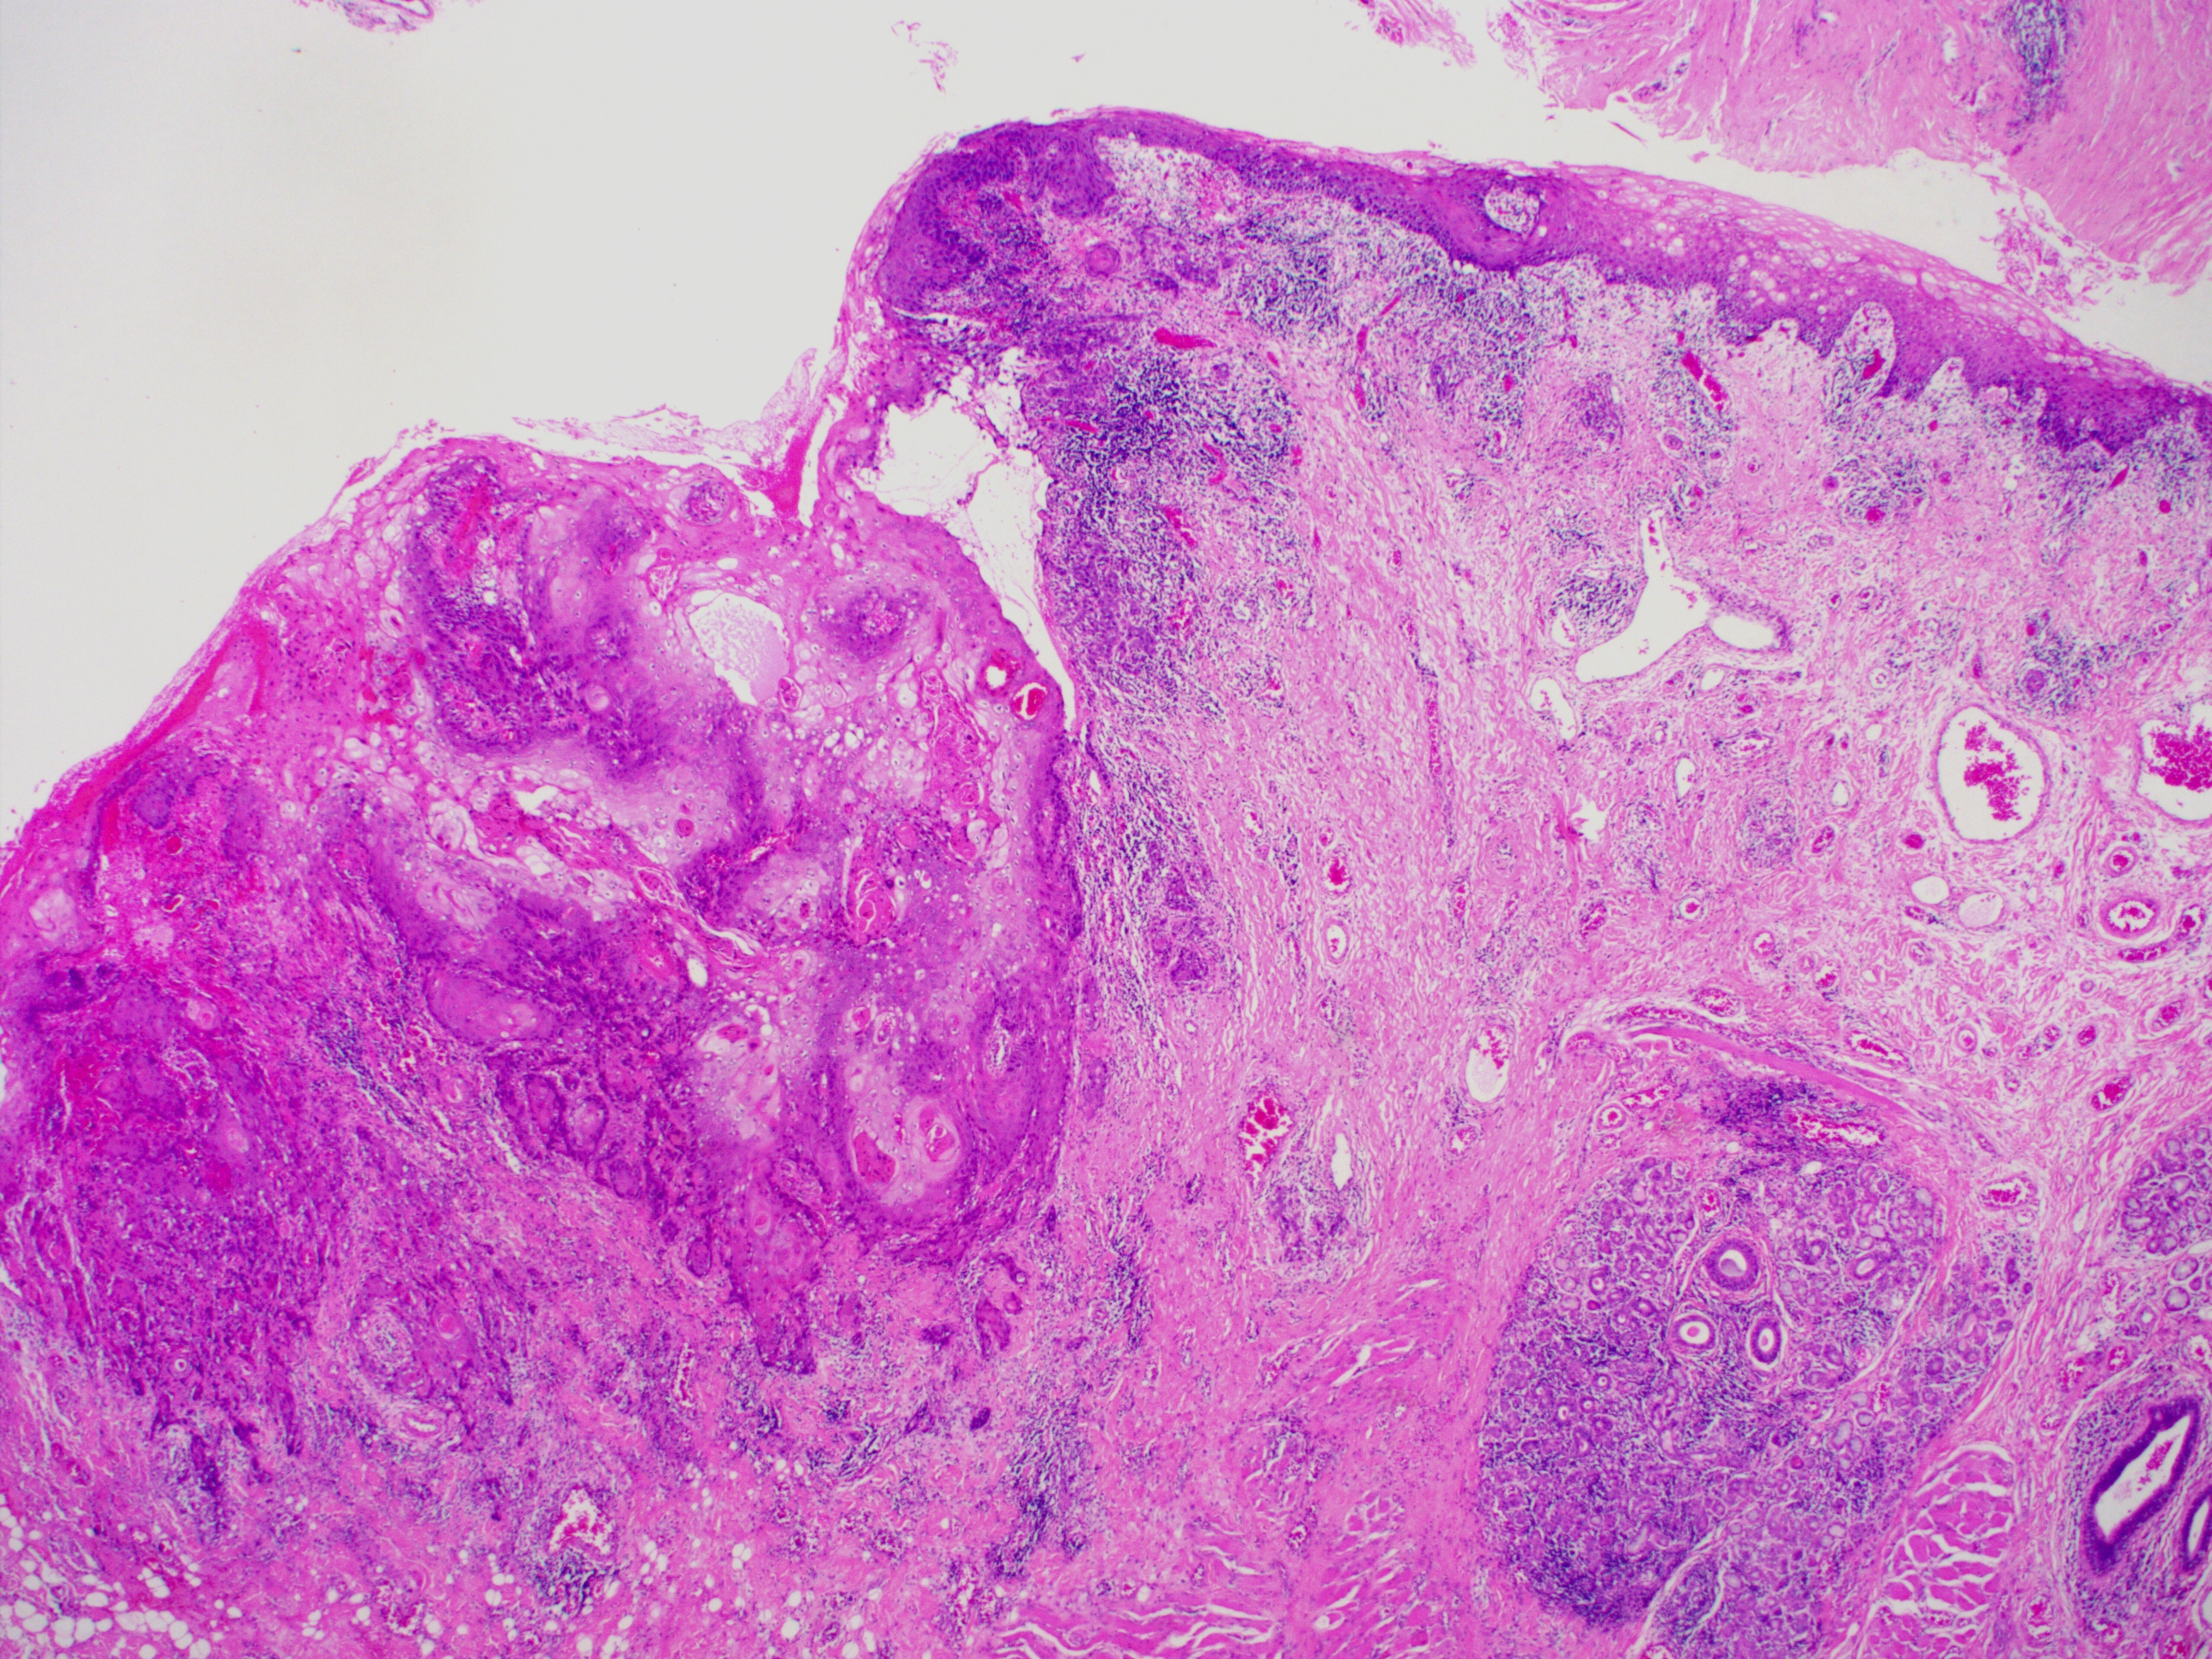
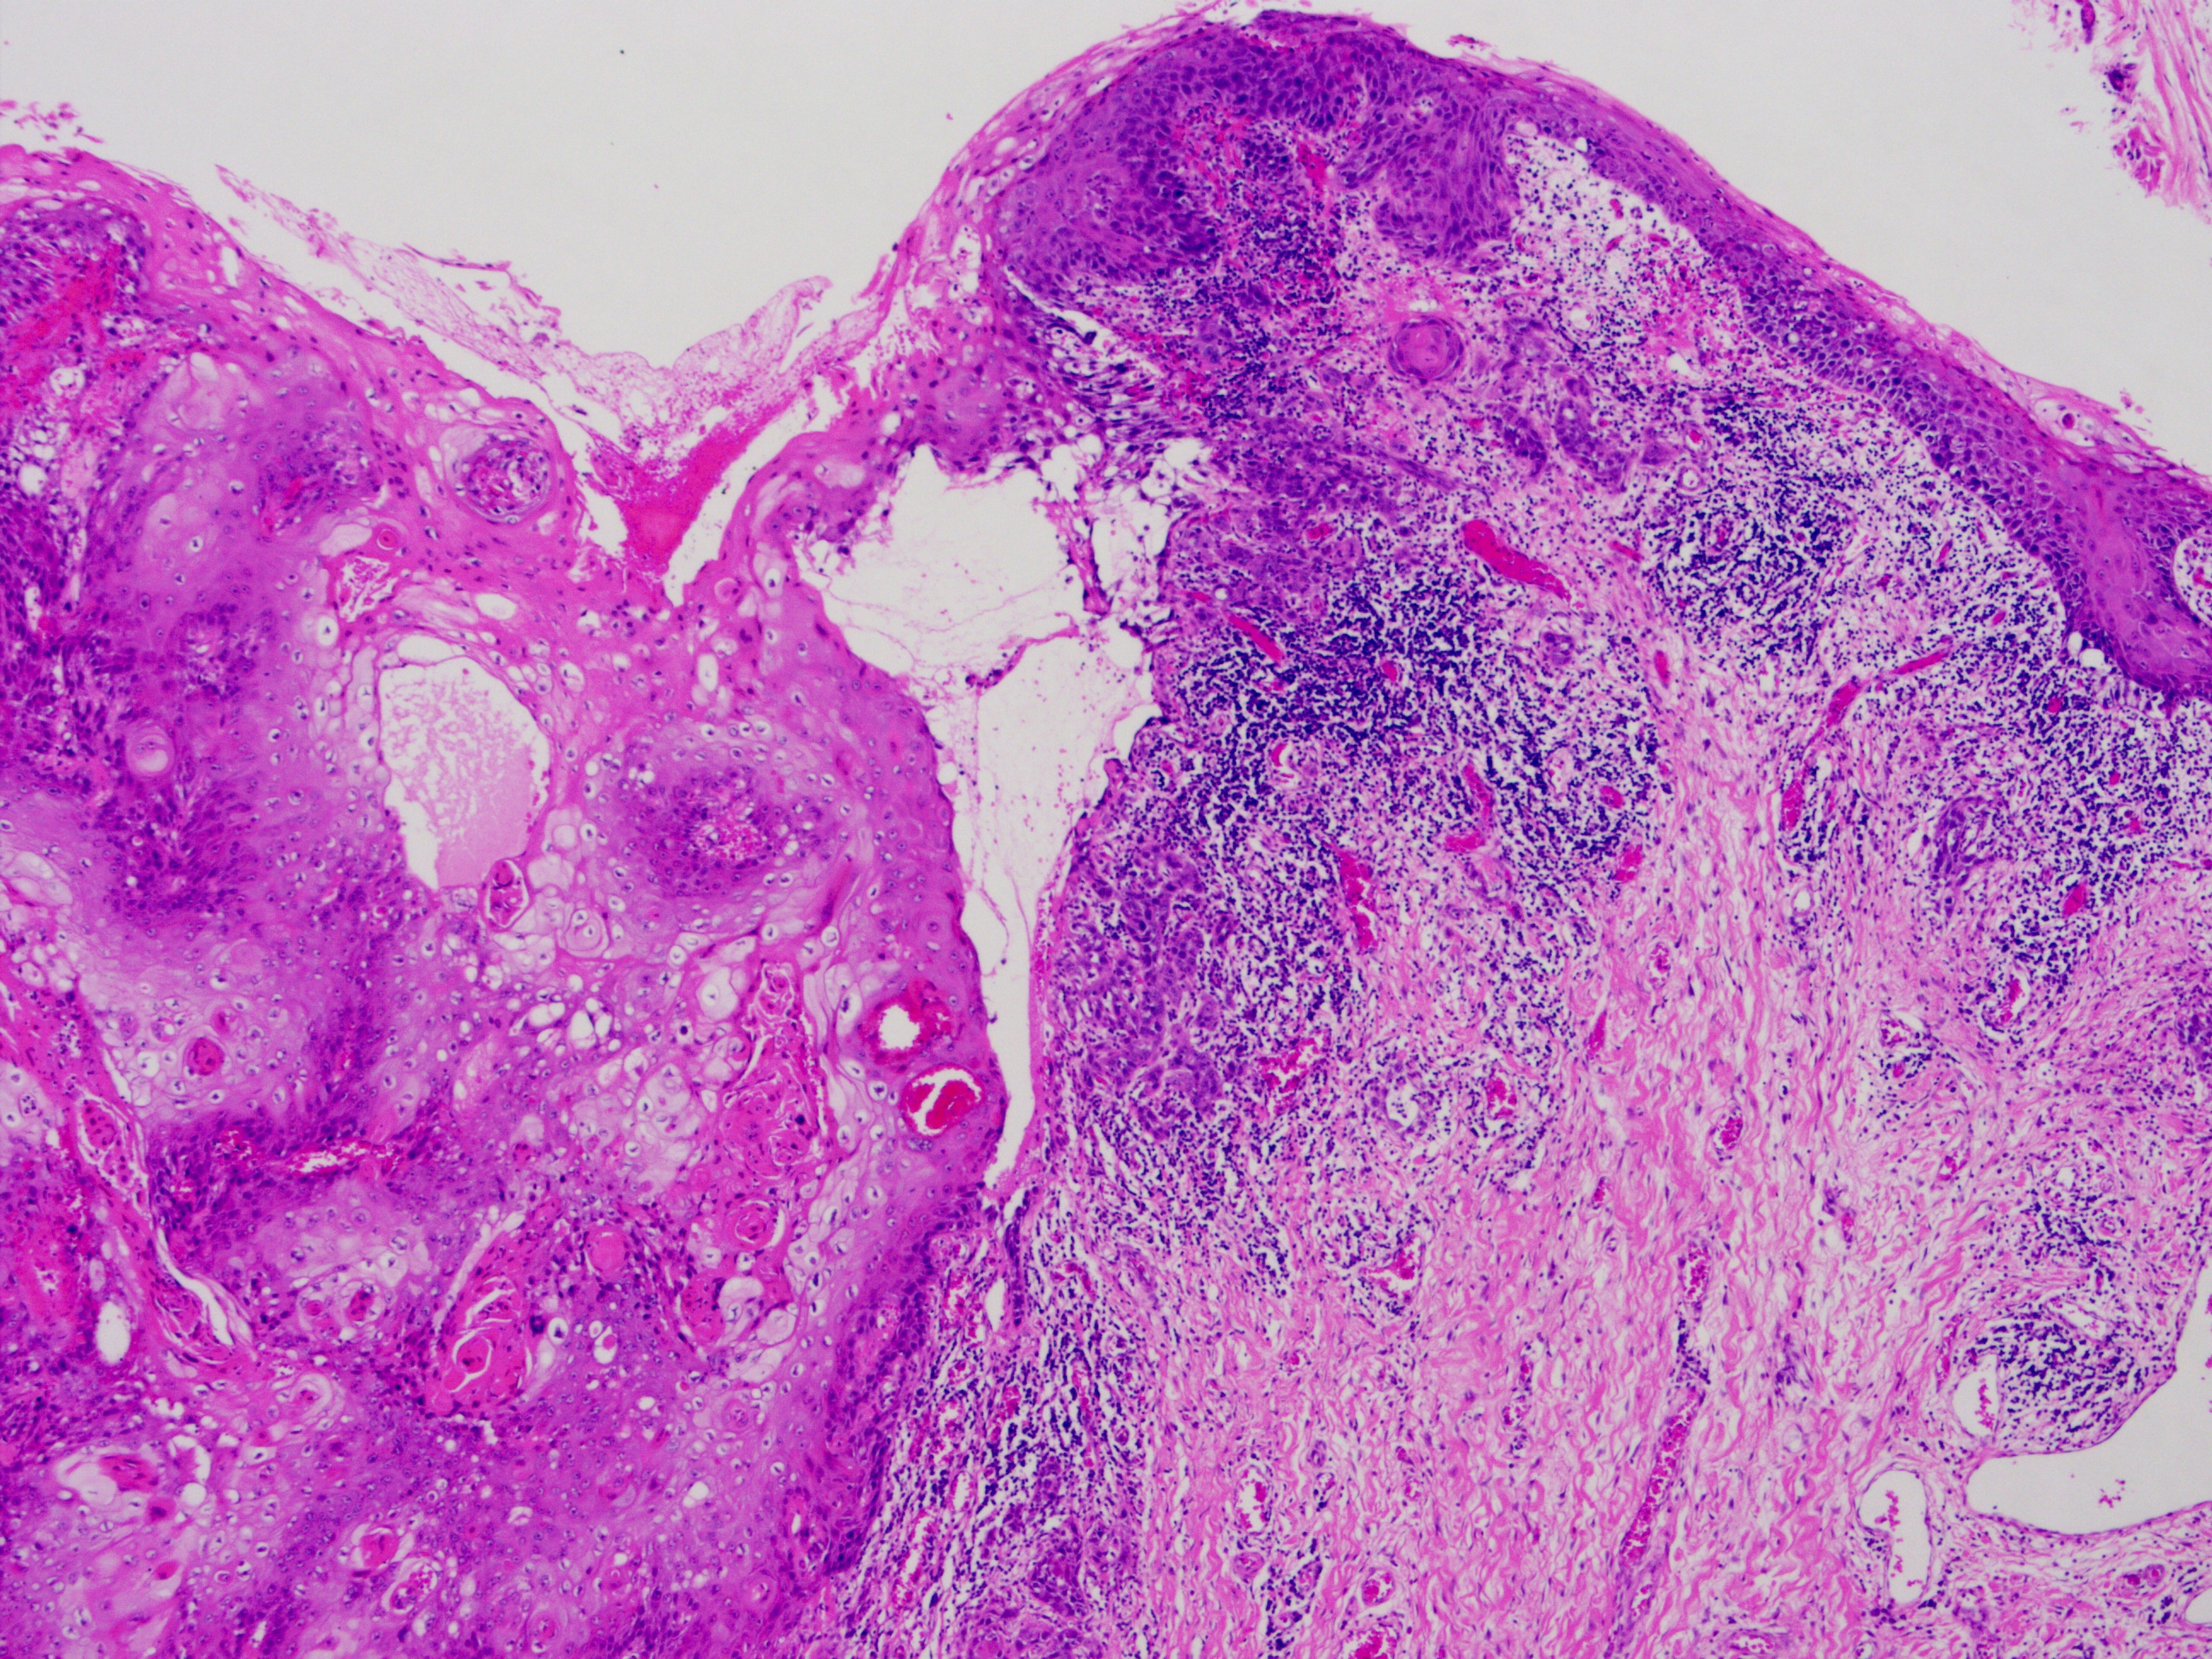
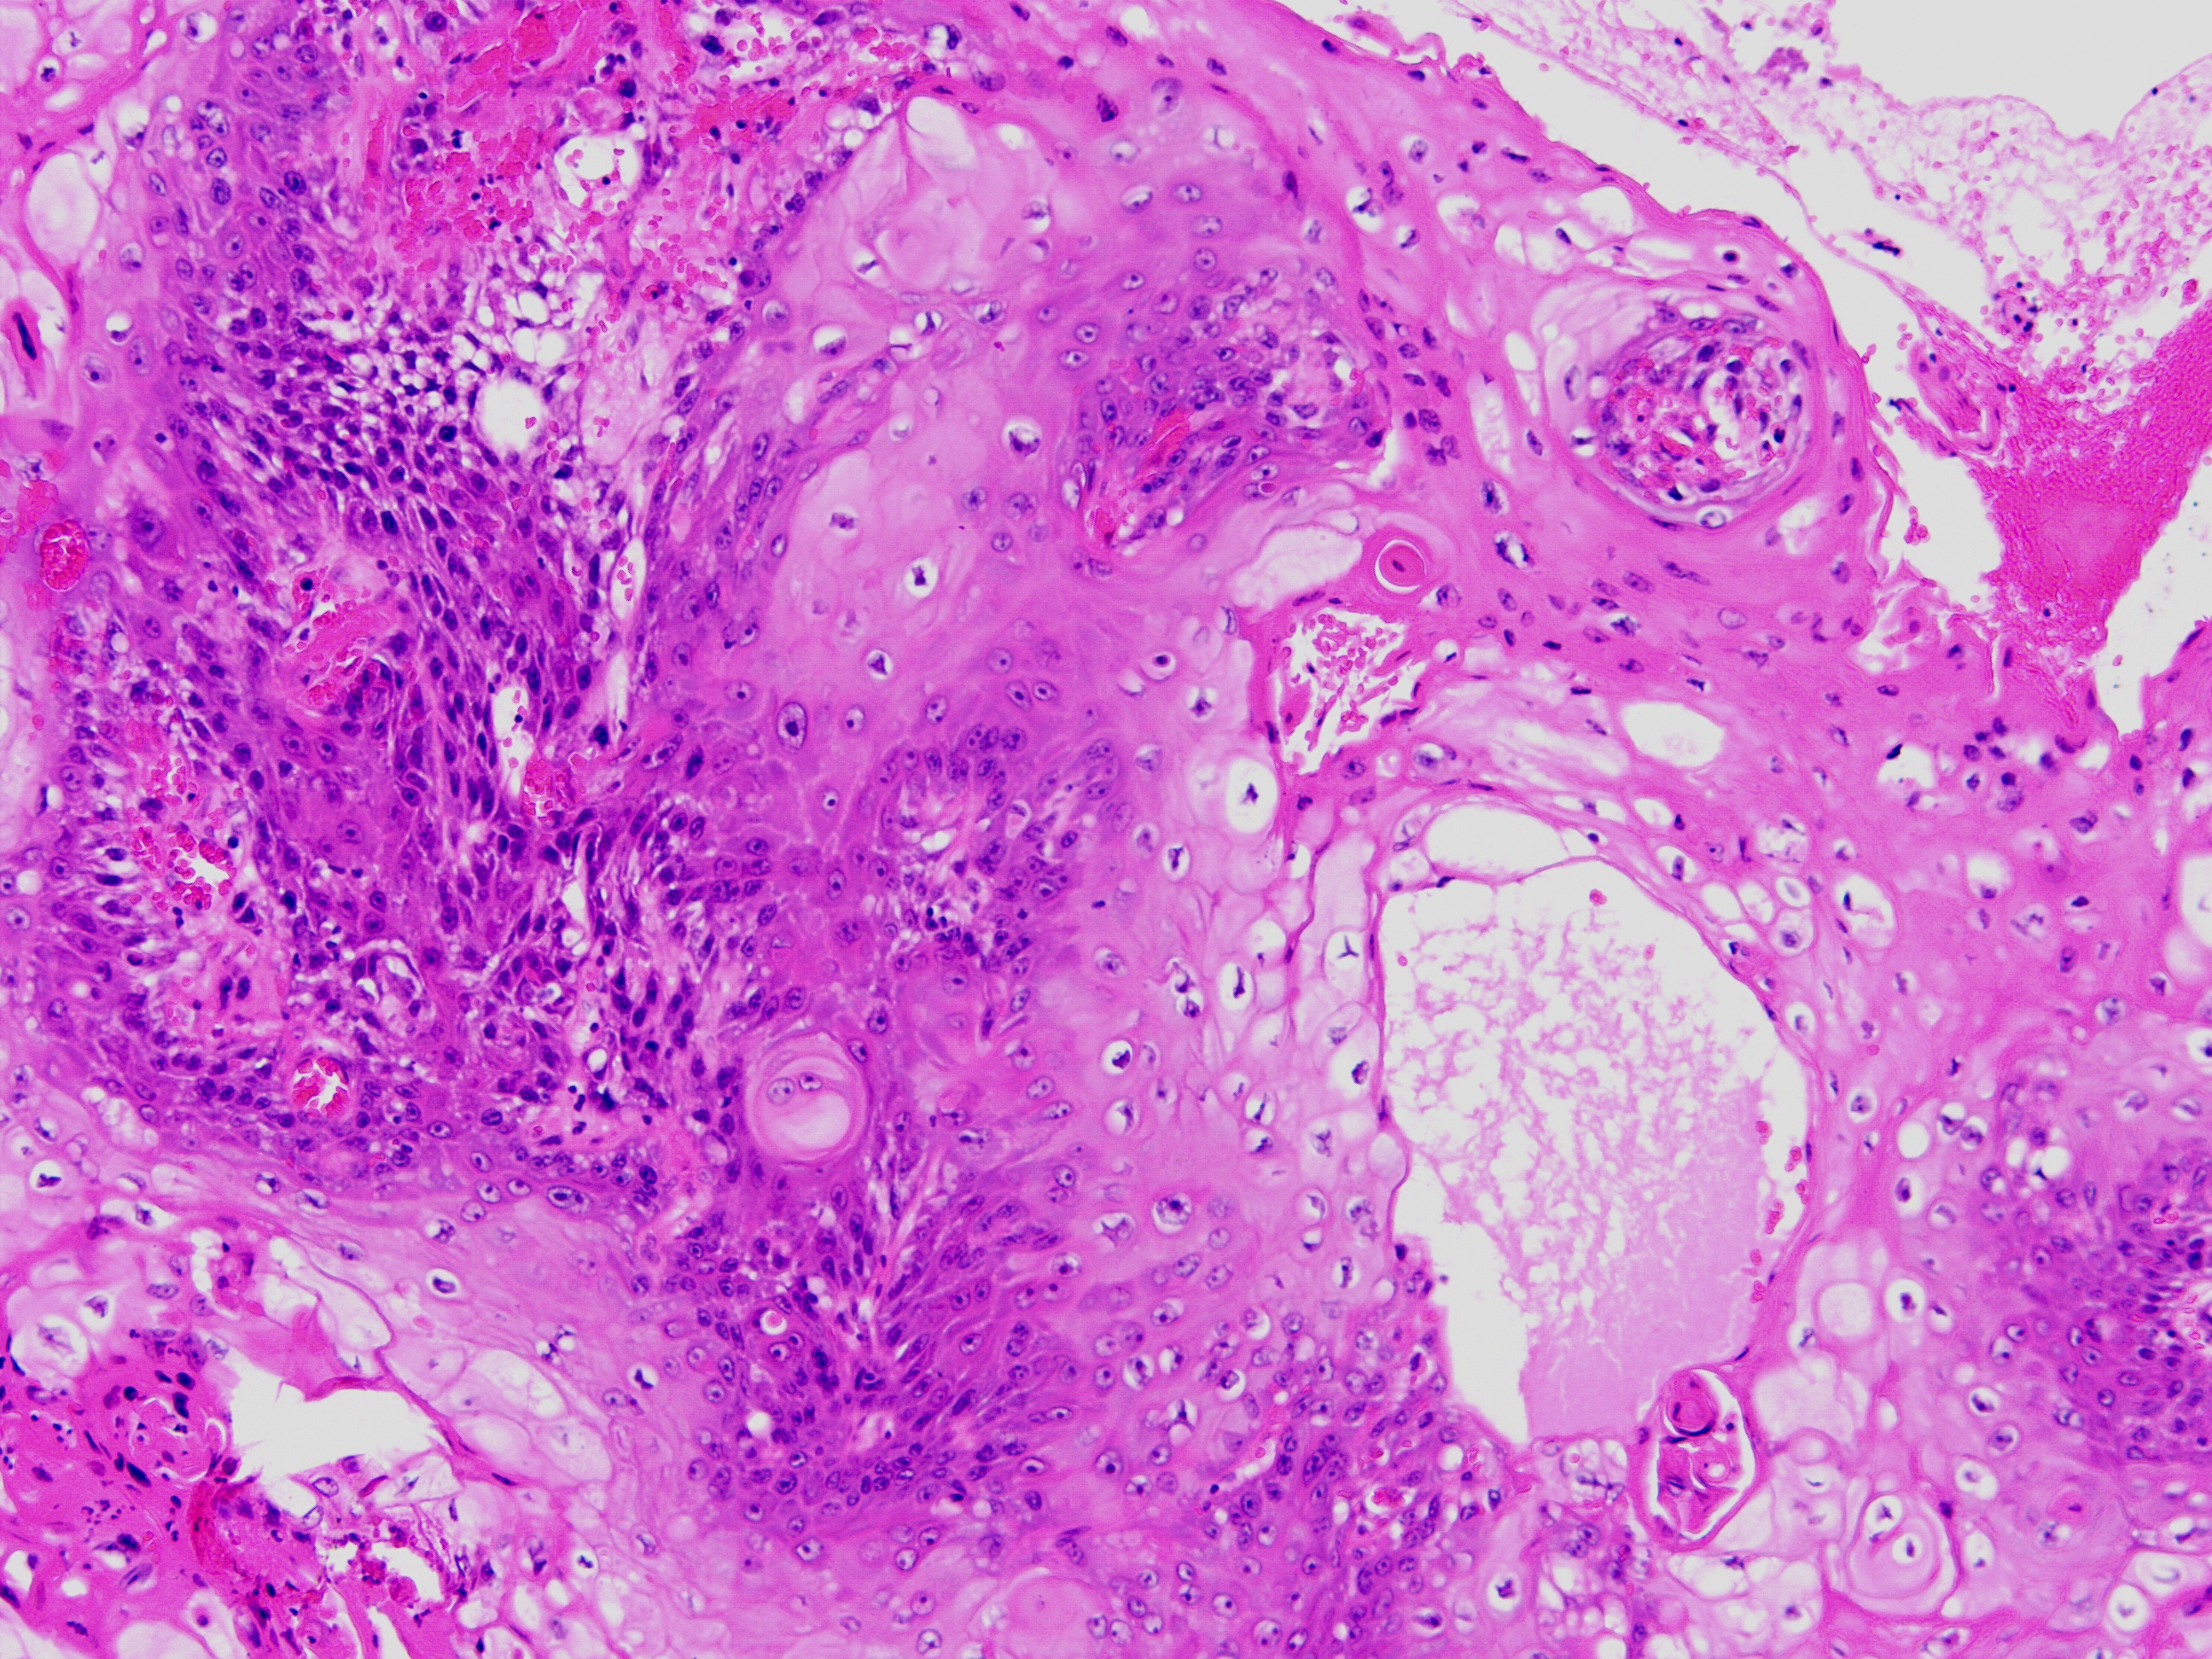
H&E-stained tissue from a patient who had surgery for a lesion of the gingiva or jaw. The photos show the lesion using 2x, 4x and 10x objectives, in that order.
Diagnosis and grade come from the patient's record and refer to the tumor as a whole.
Diagnosis: squamous cell carcinoma
Differentiation: well differentiated